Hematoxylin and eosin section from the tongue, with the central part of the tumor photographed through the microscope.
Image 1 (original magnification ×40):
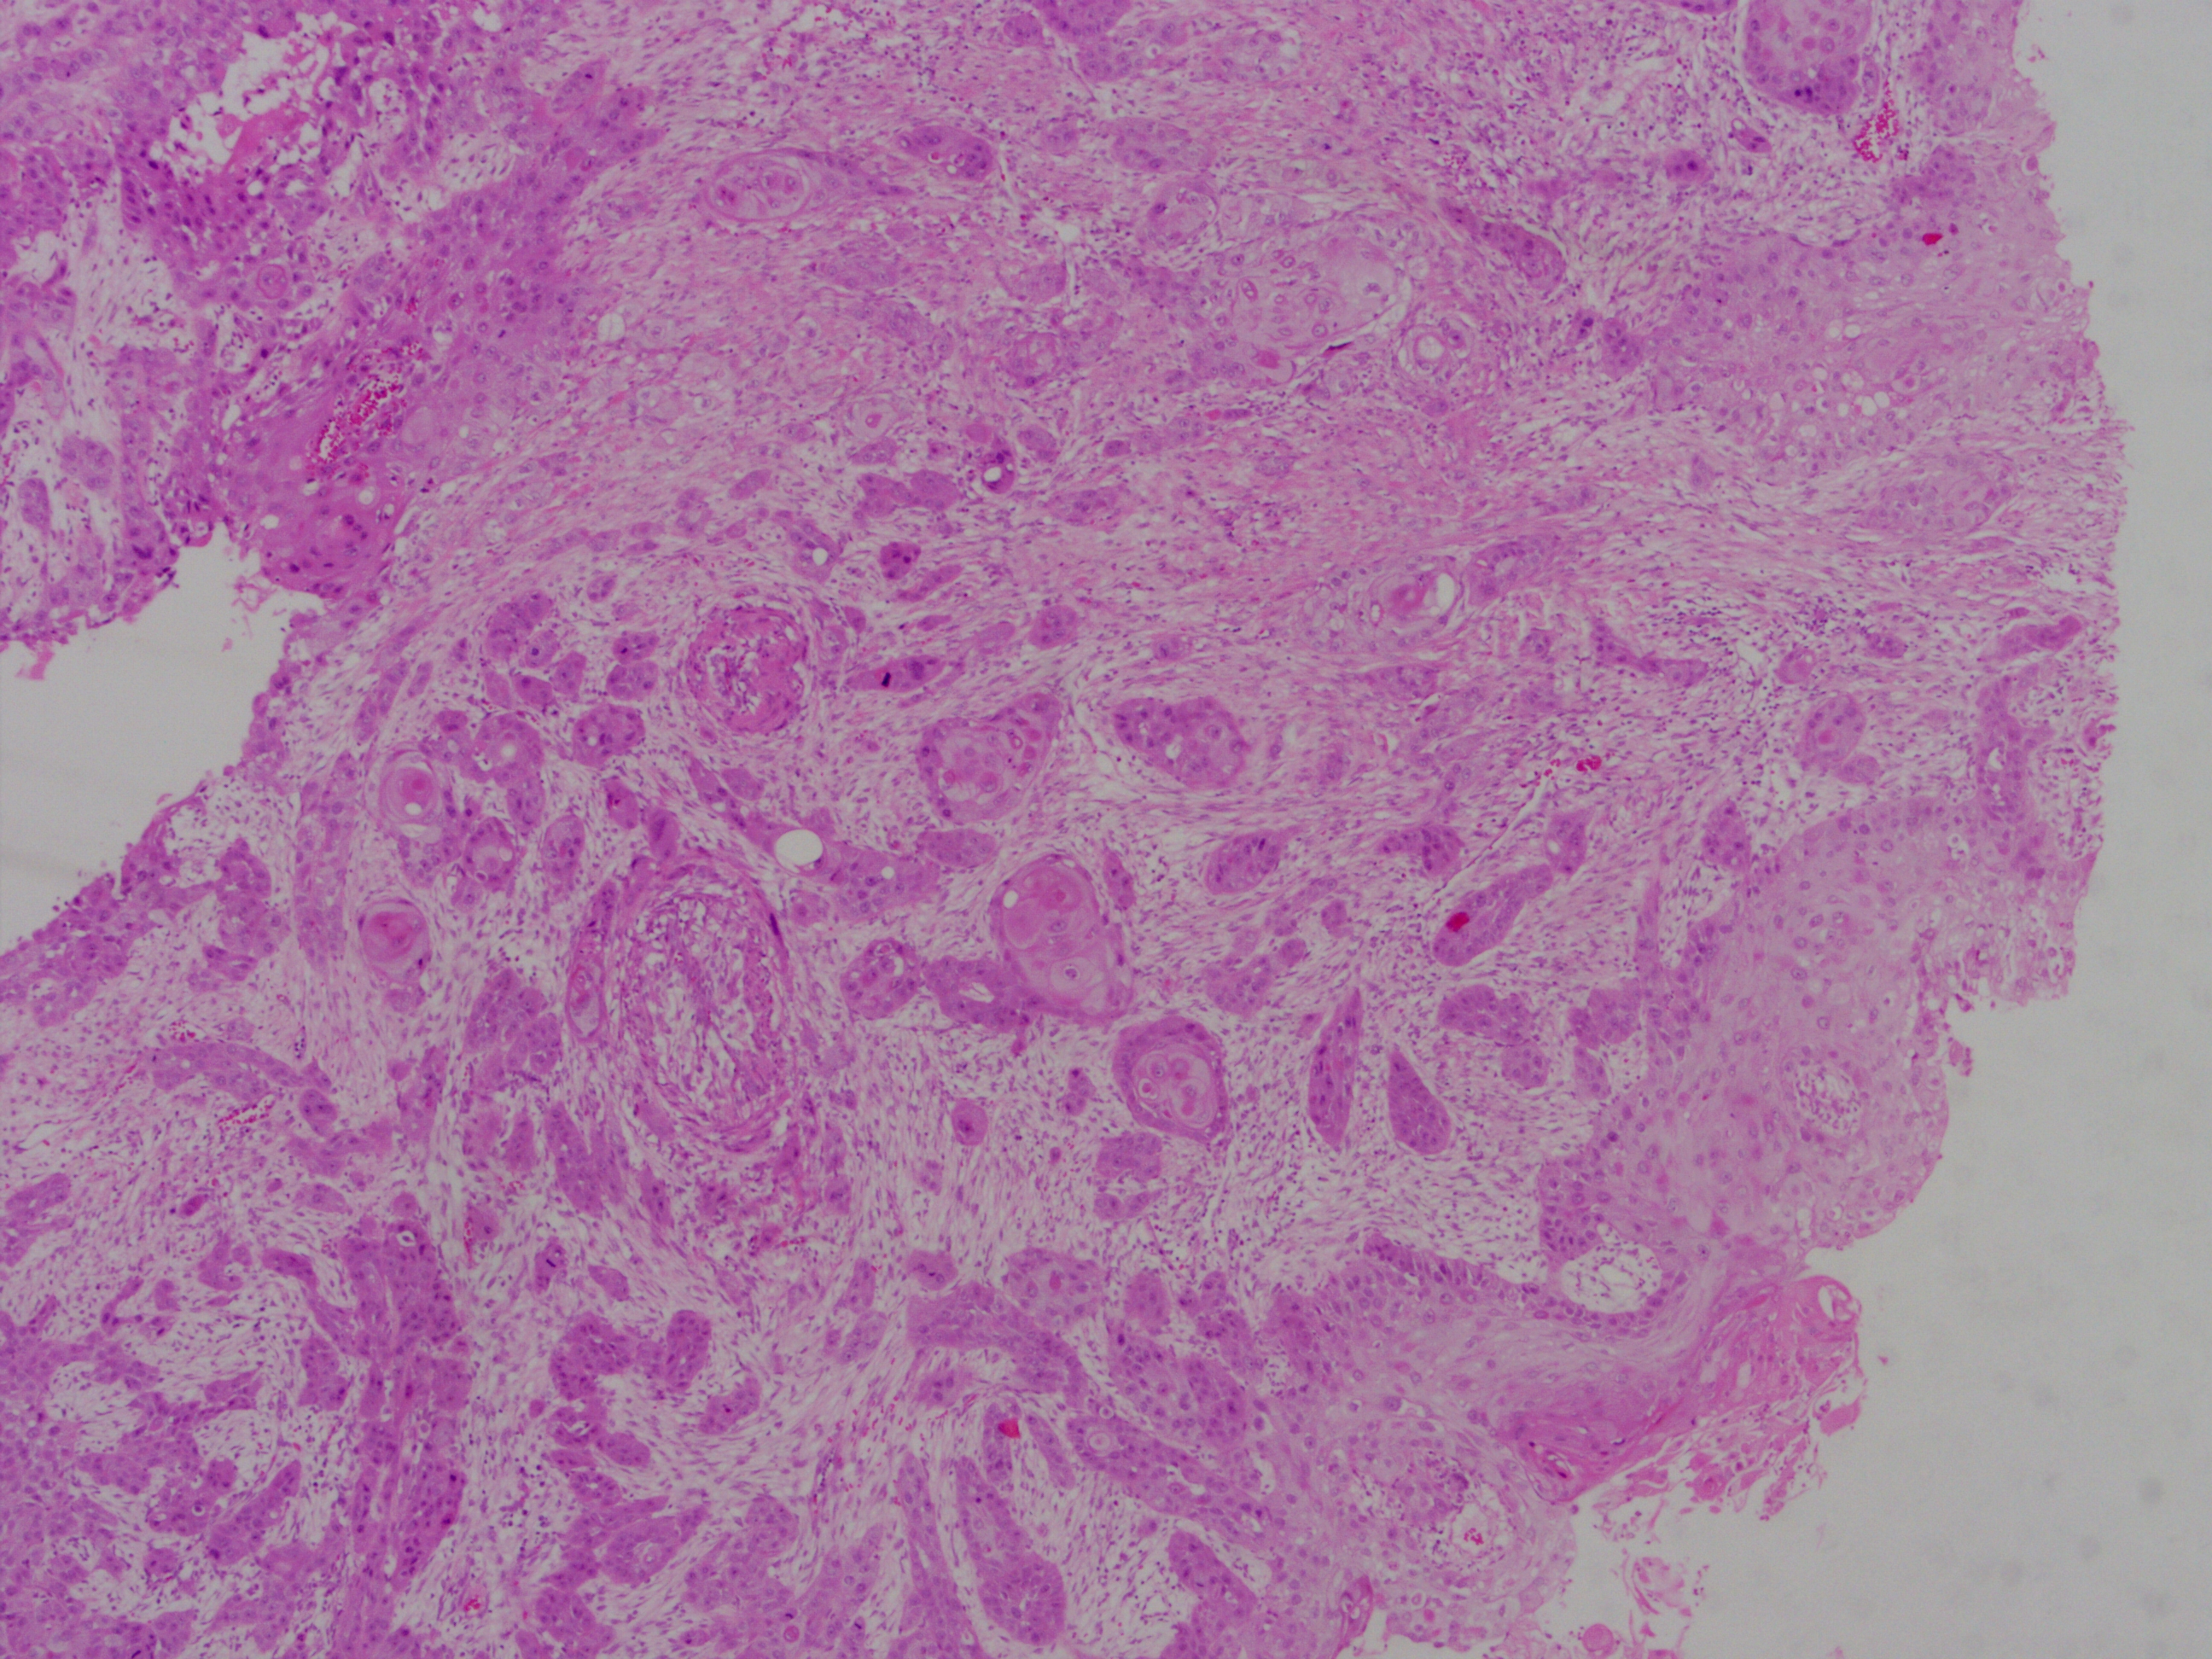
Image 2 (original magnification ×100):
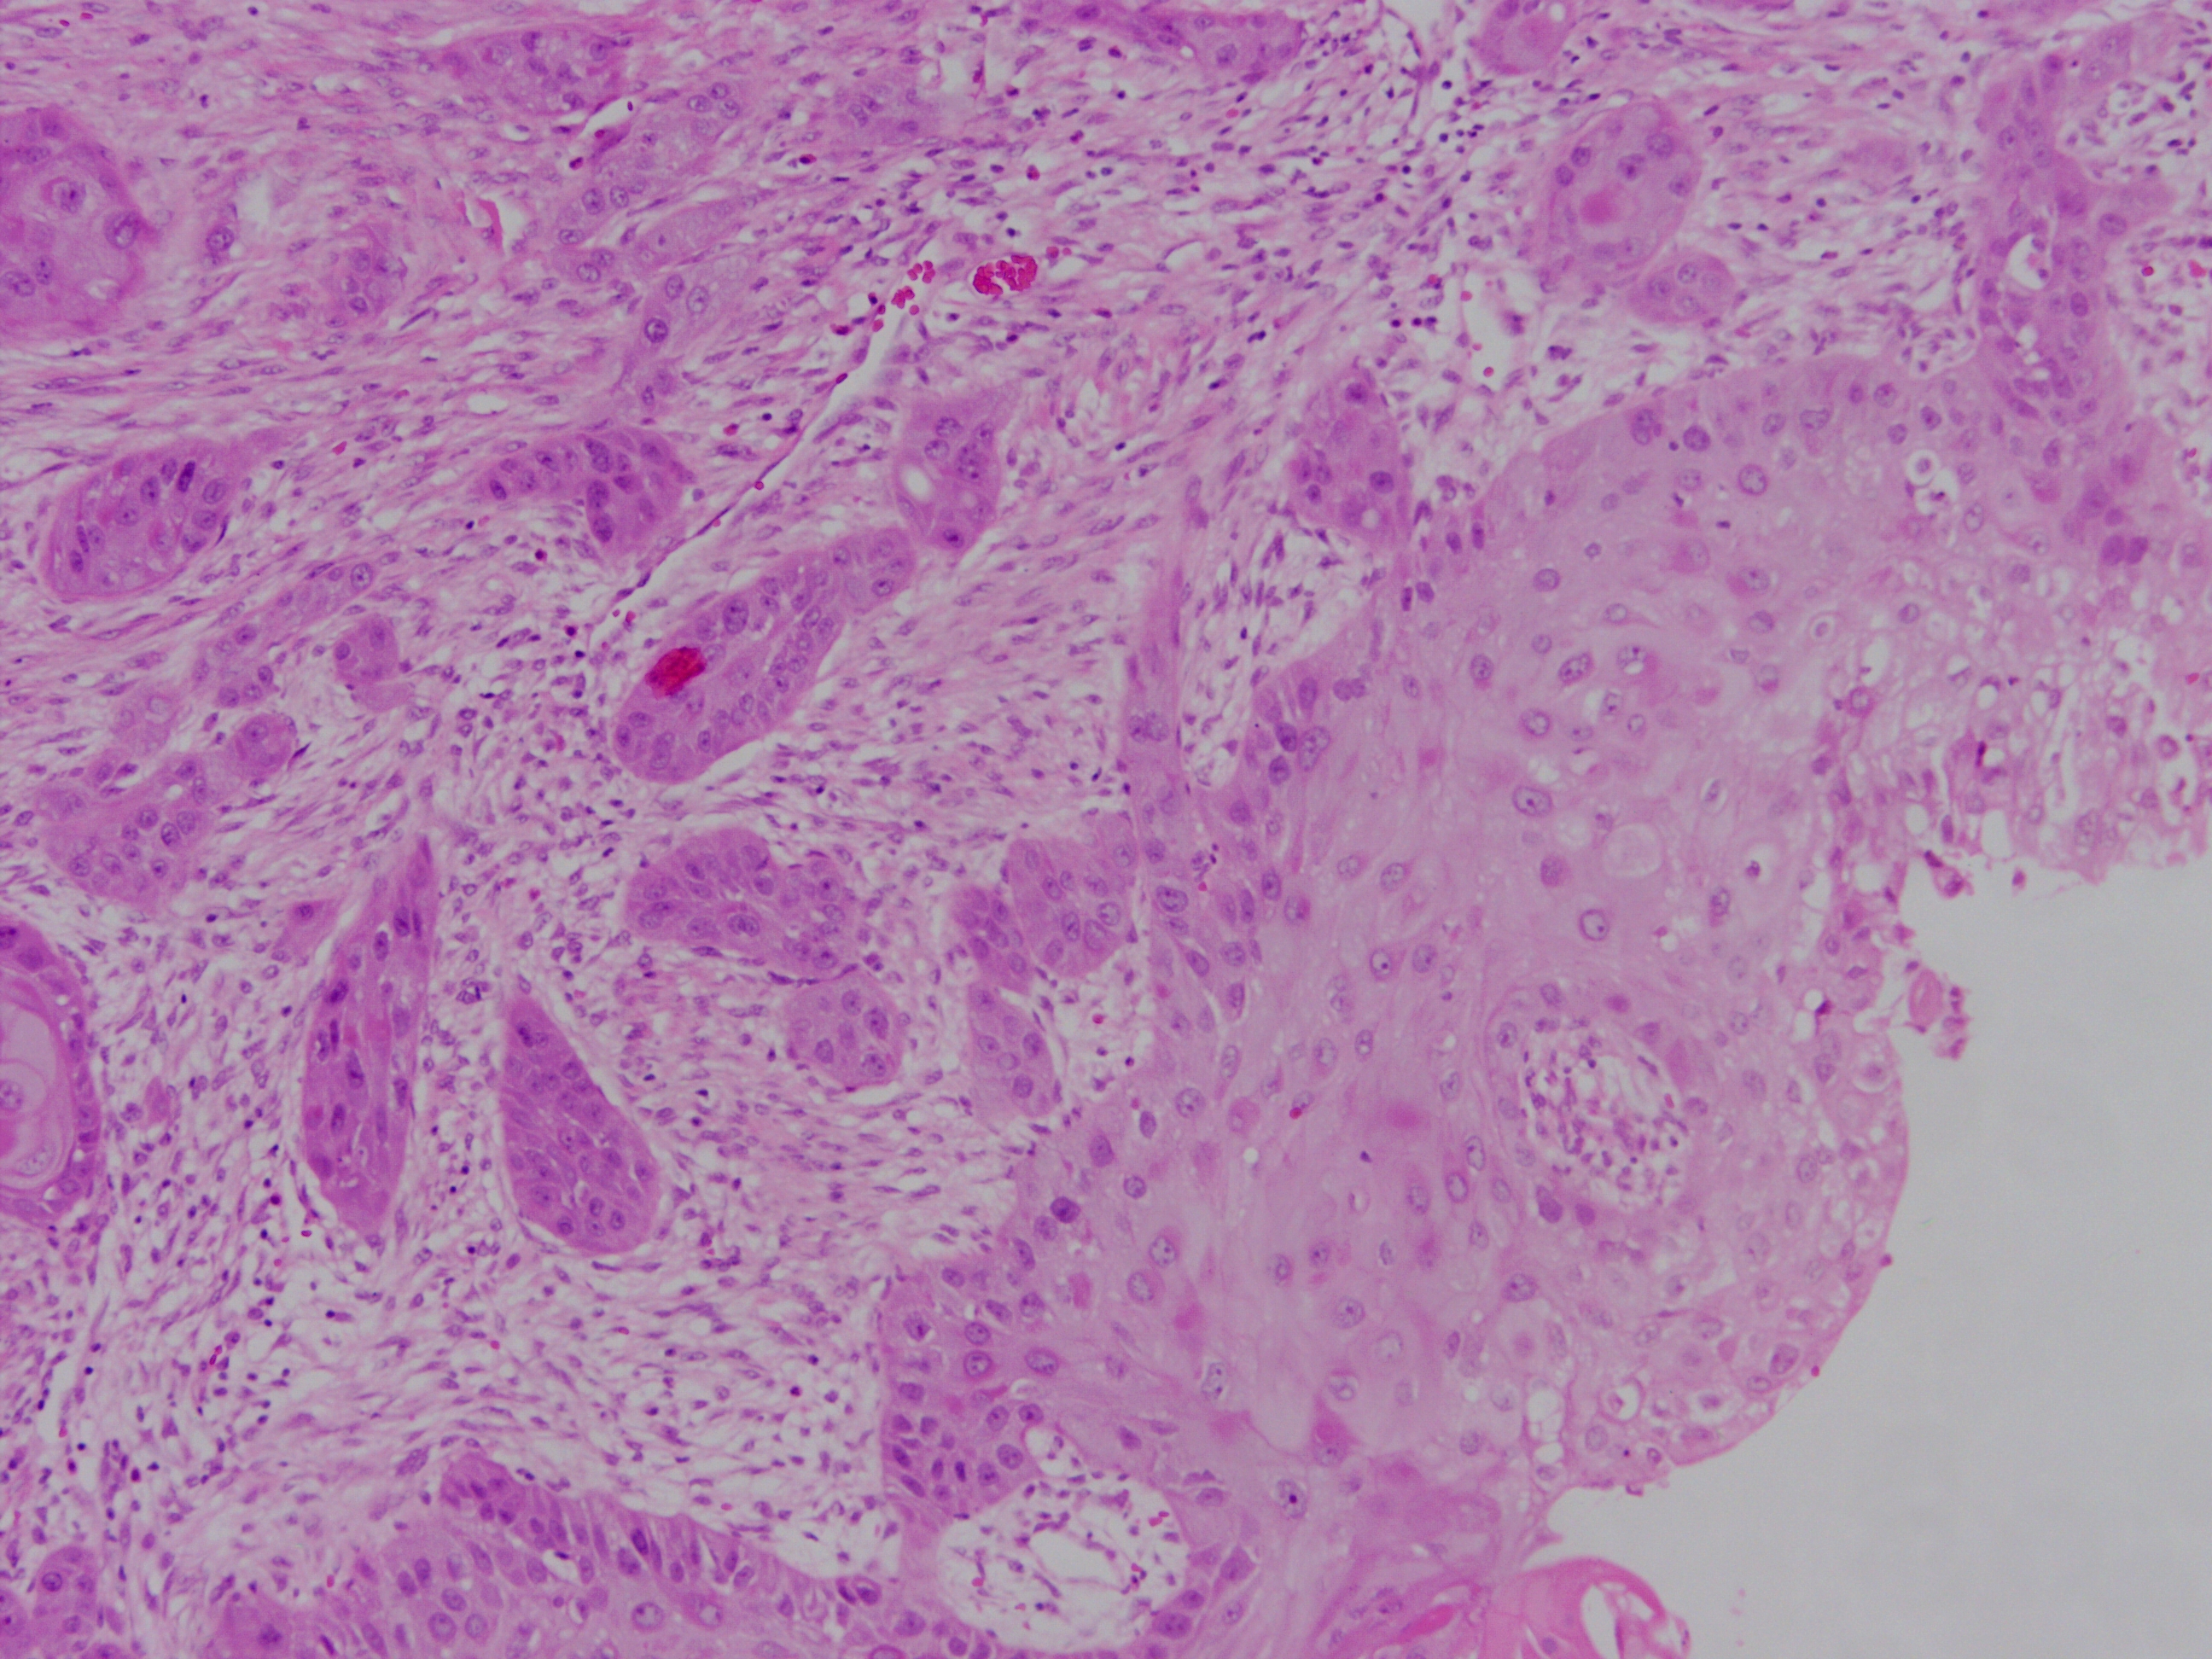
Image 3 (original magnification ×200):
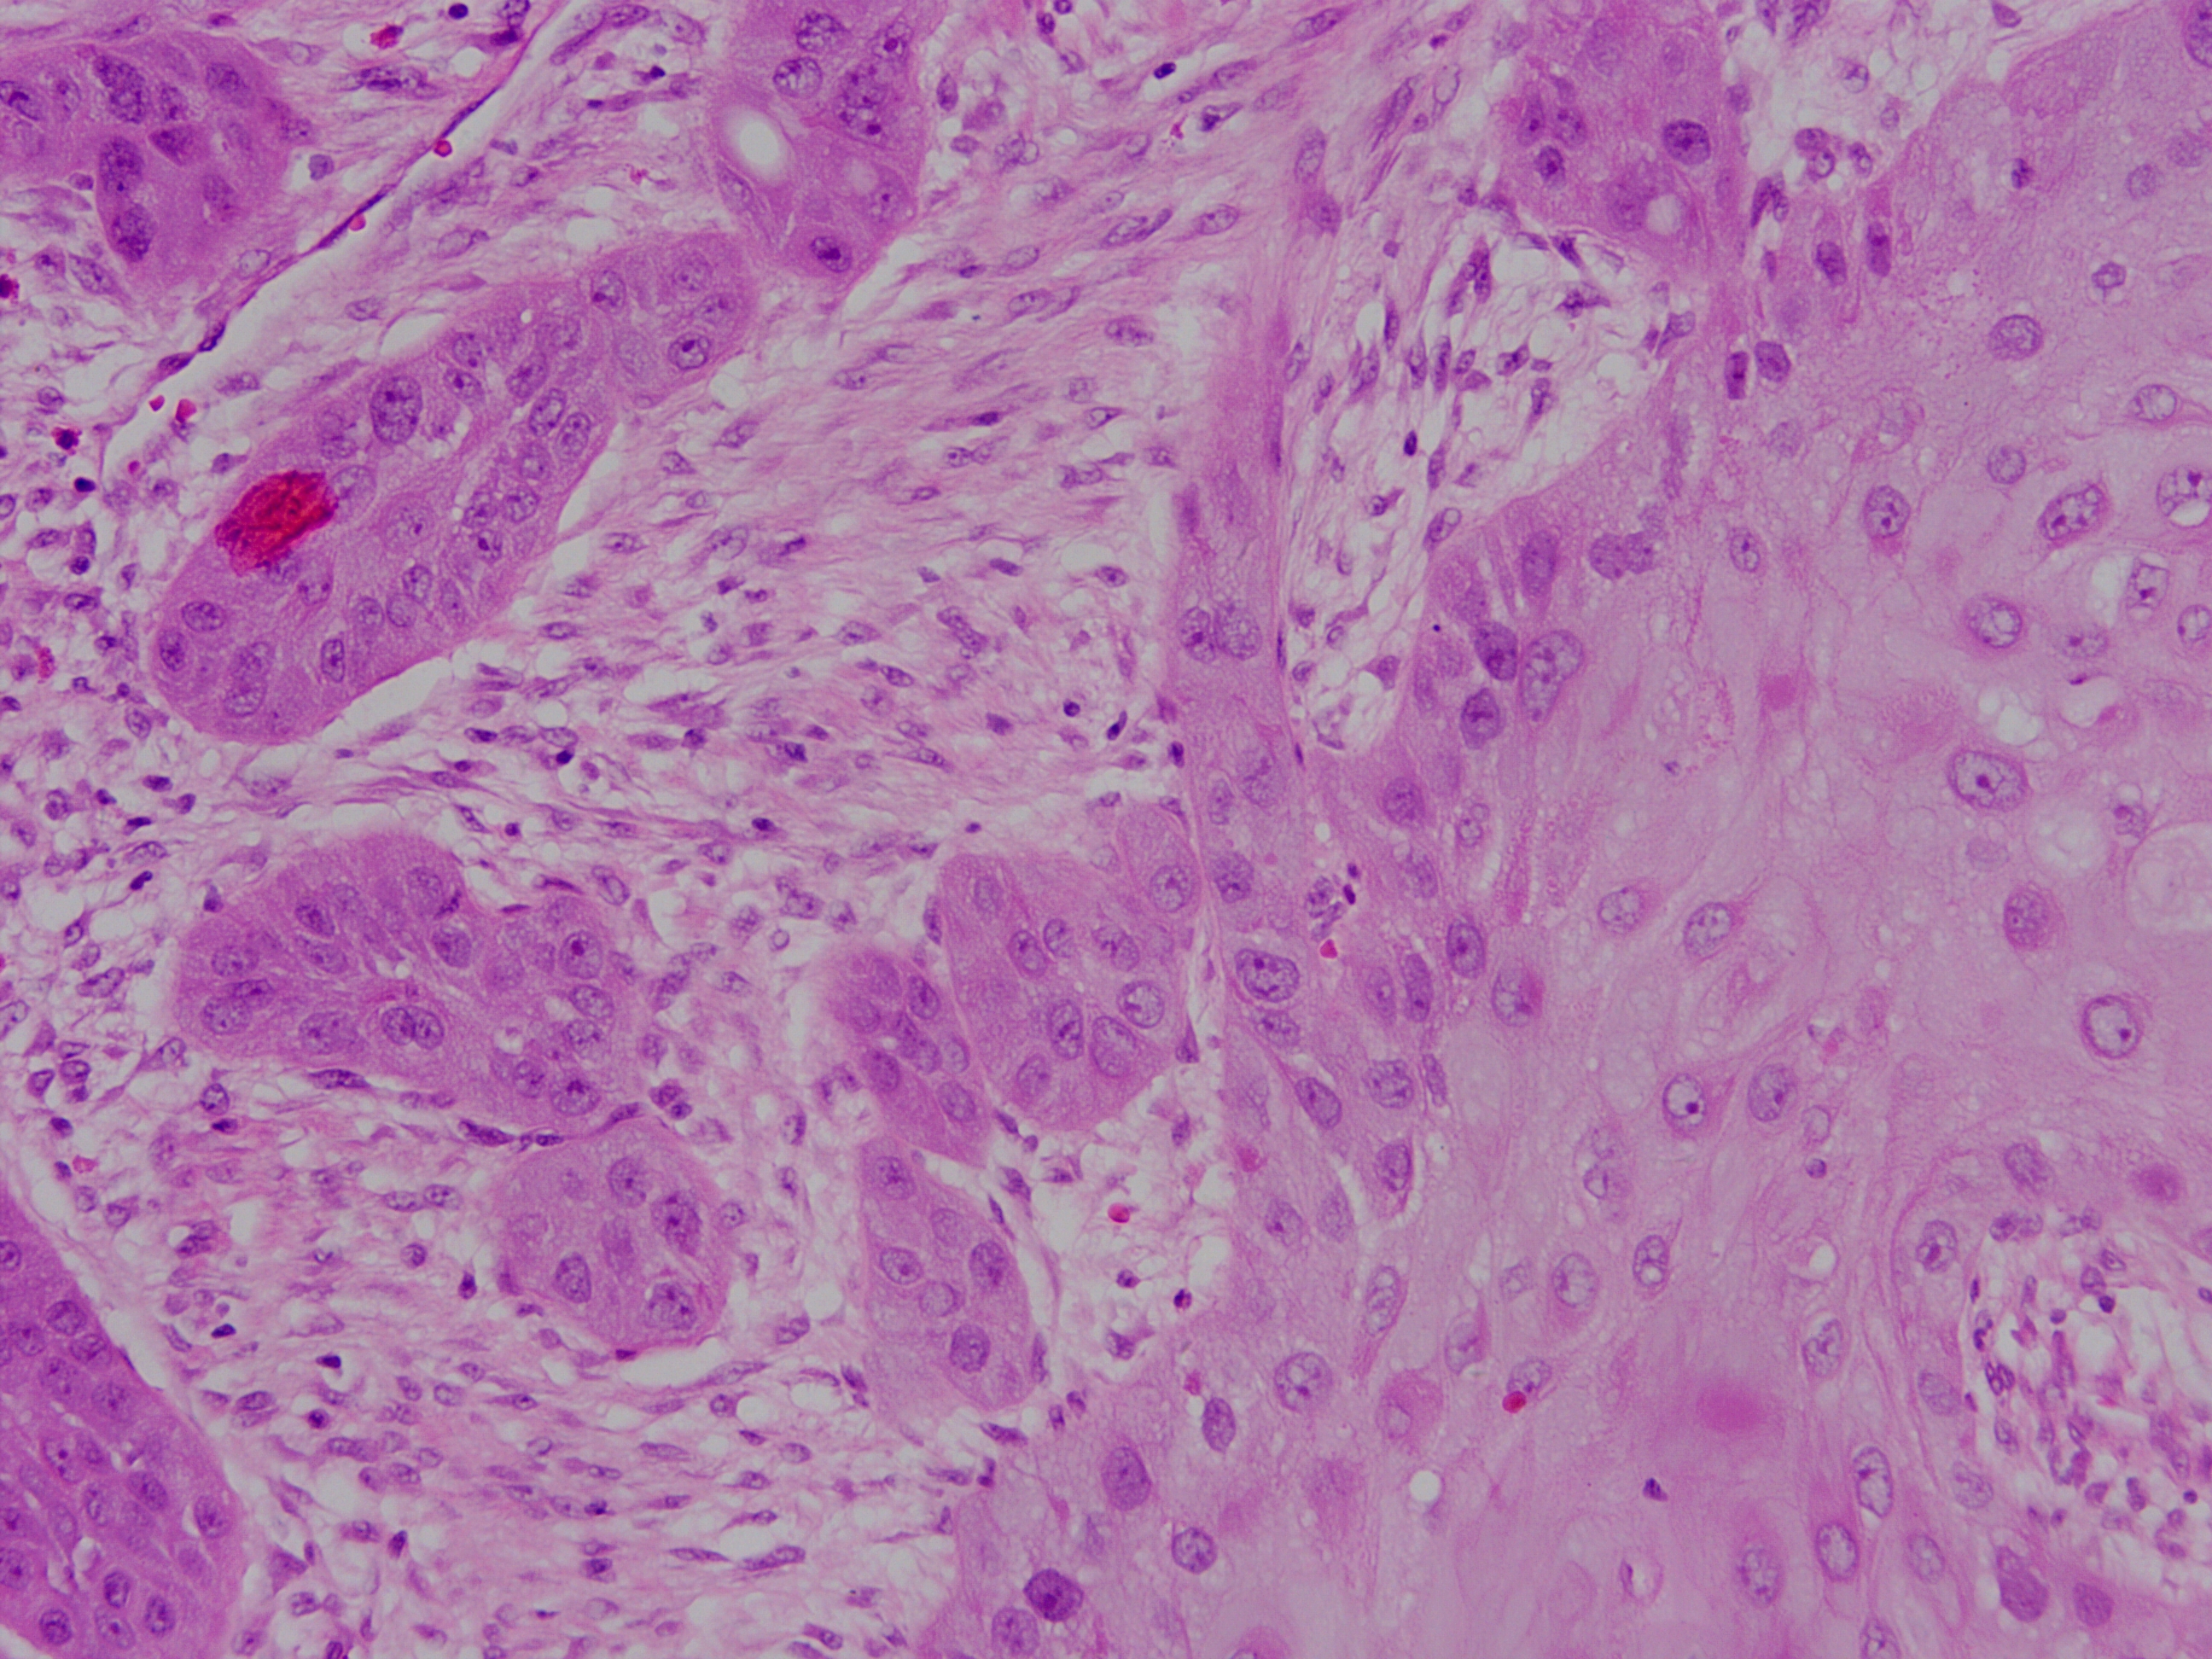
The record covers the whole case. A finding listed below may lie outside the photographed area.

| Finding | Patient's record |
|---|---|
| Diagnosis | squamous cell carcinoma |
| Differentiation | well differentiated |
| Vascular invasion | not recorded |
| Perineural invasion | not recorded |
| Metastasis to head and neck lymph nodes | not recorded |
| Surgical margin | clear of tumor |